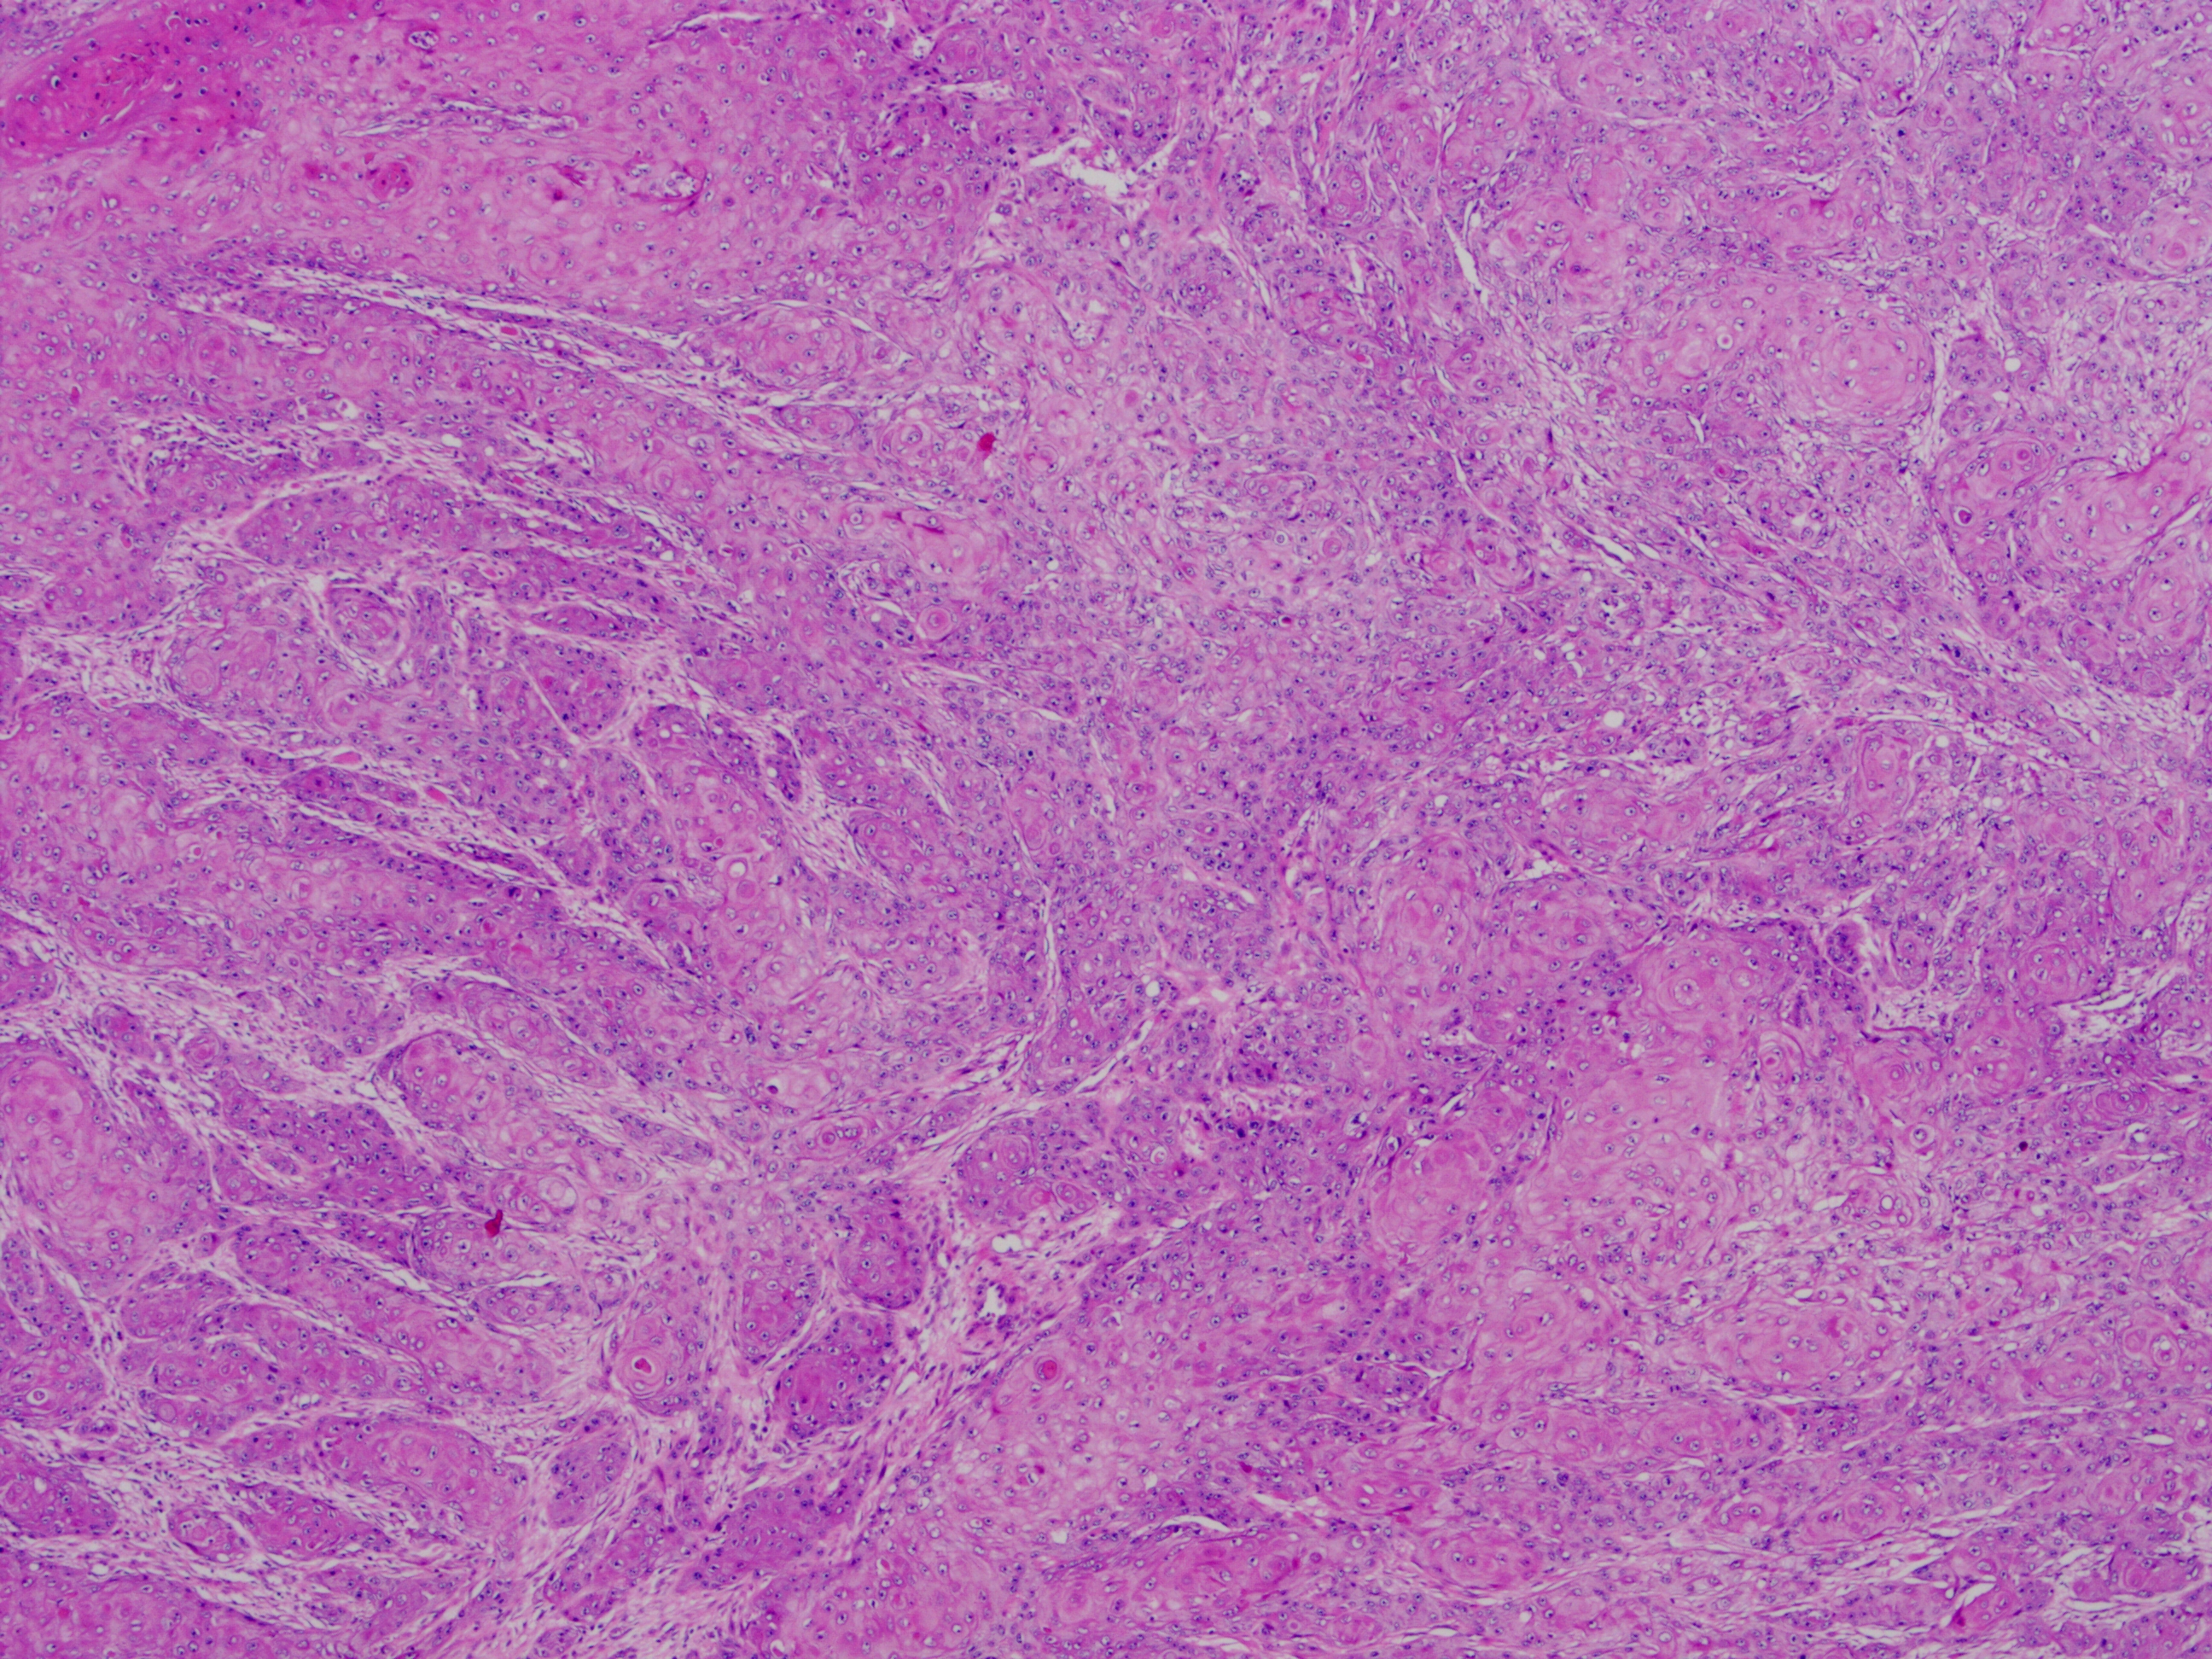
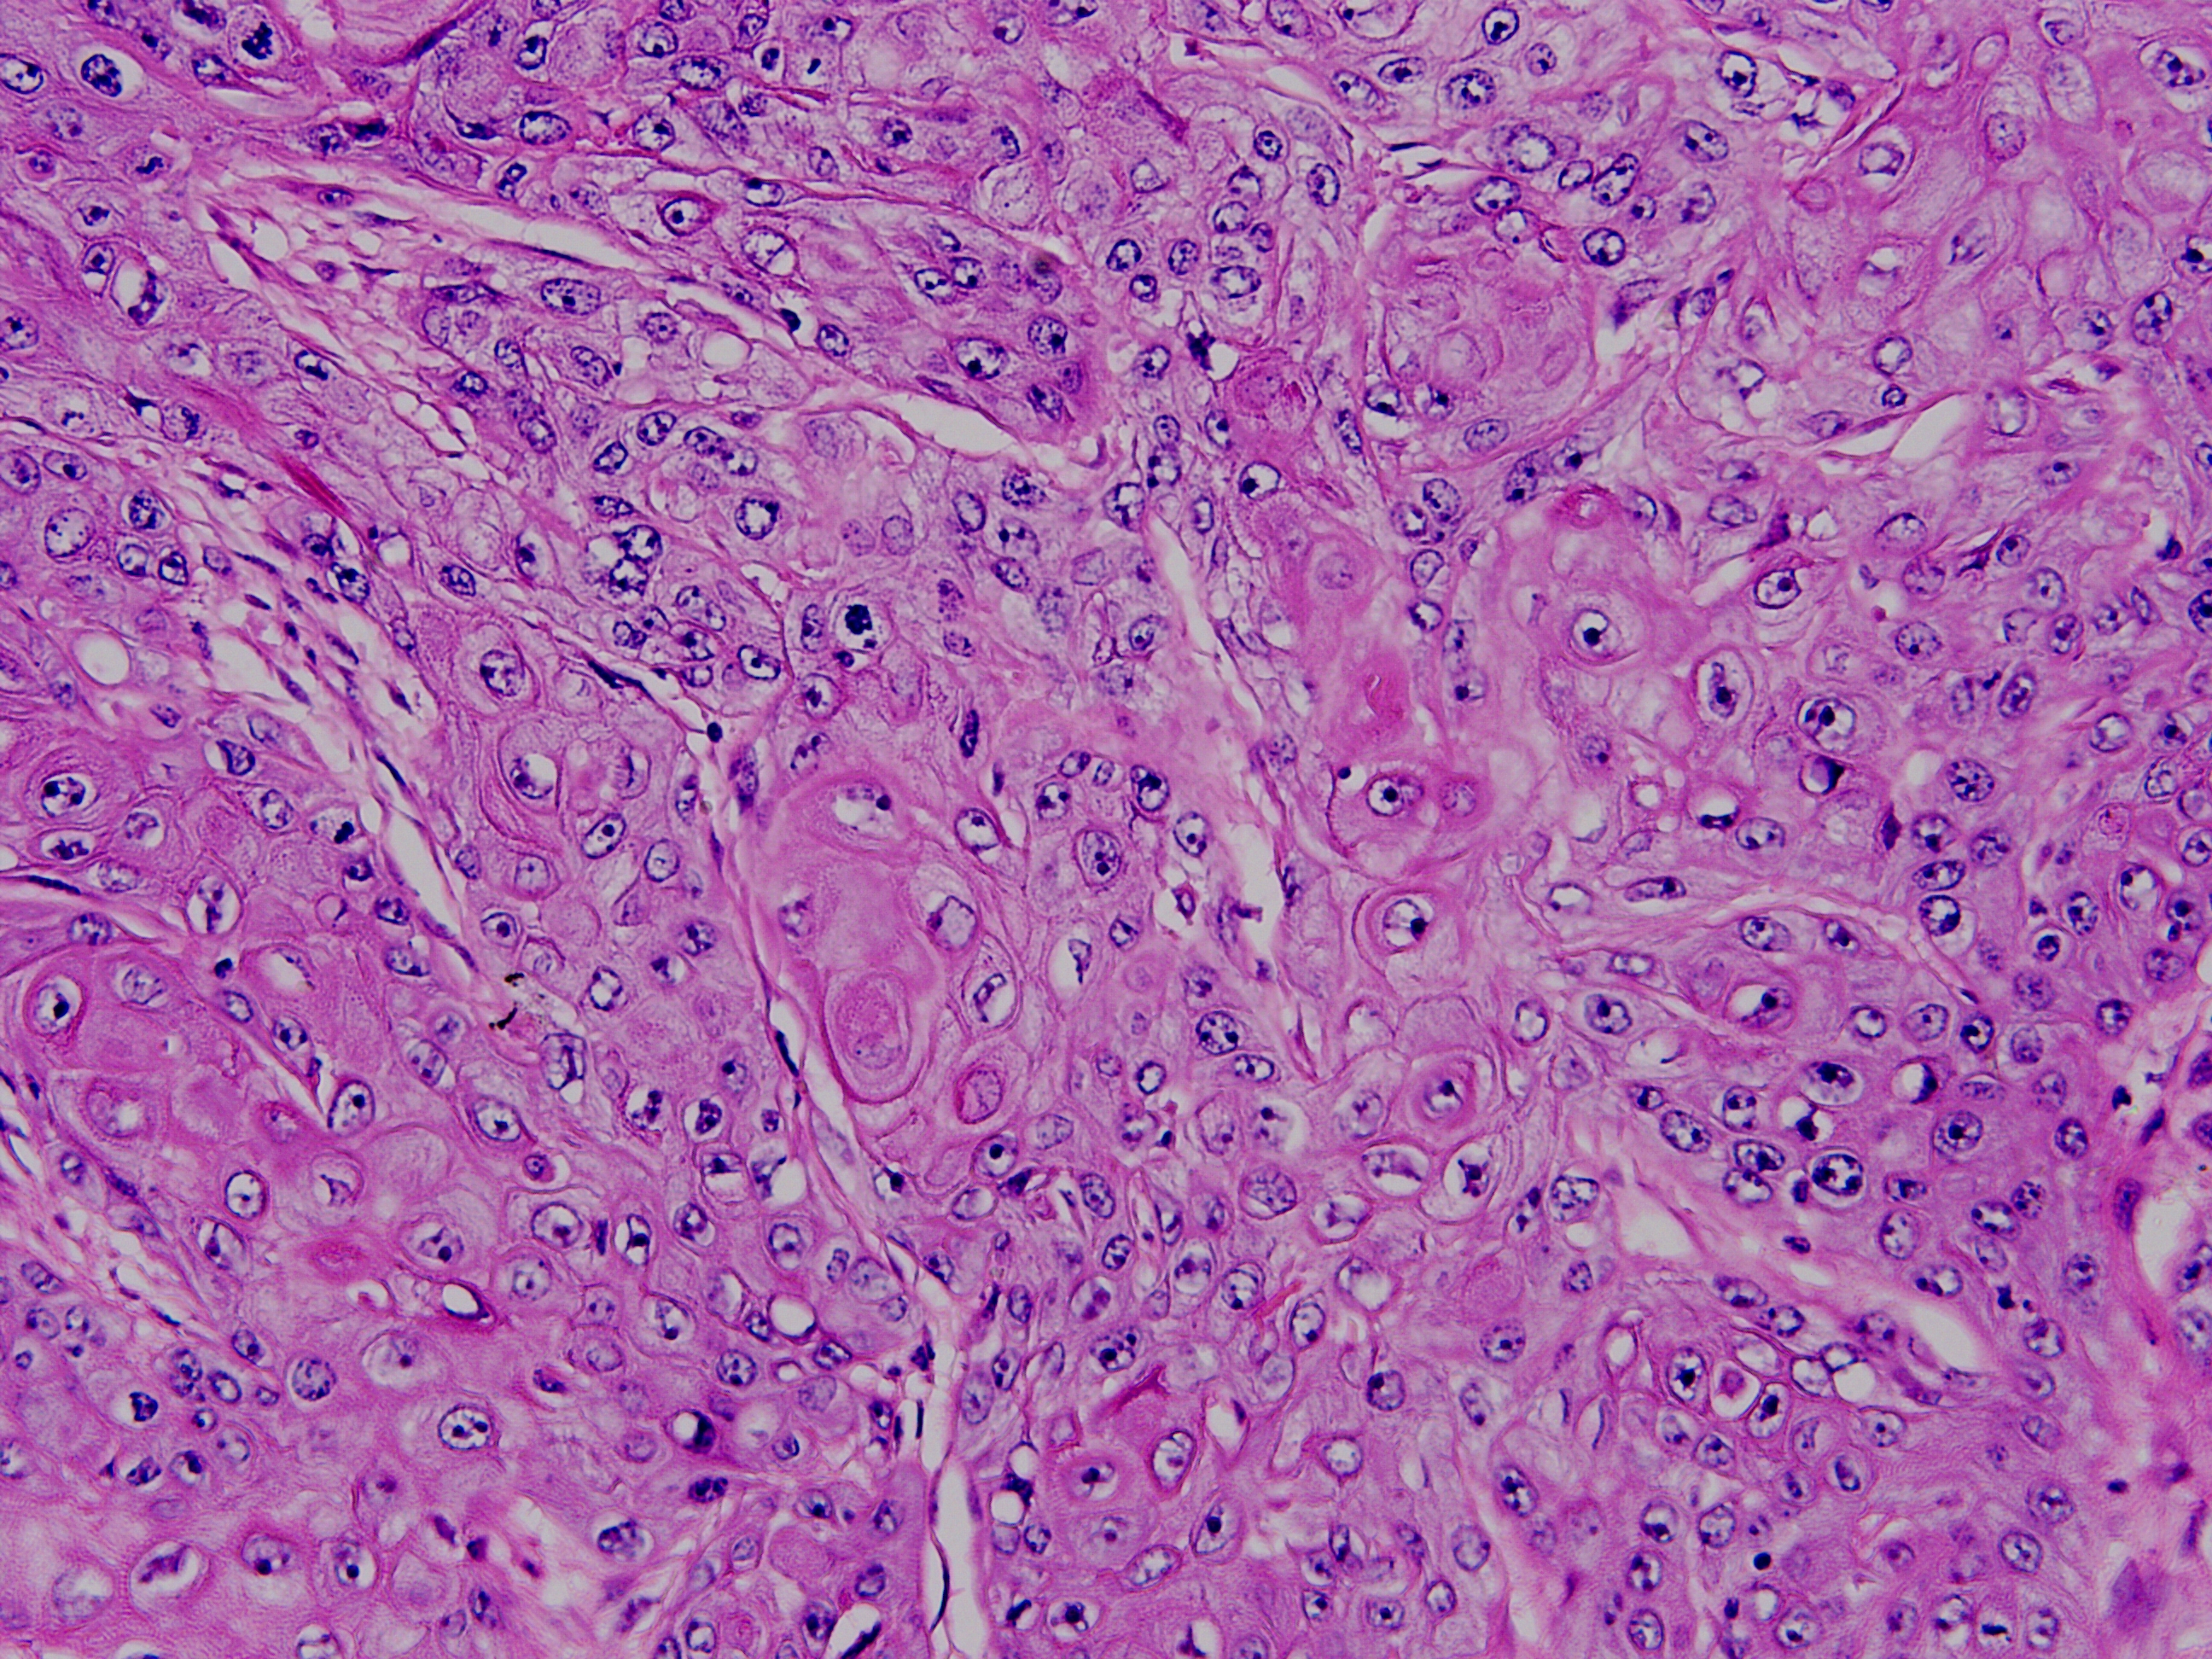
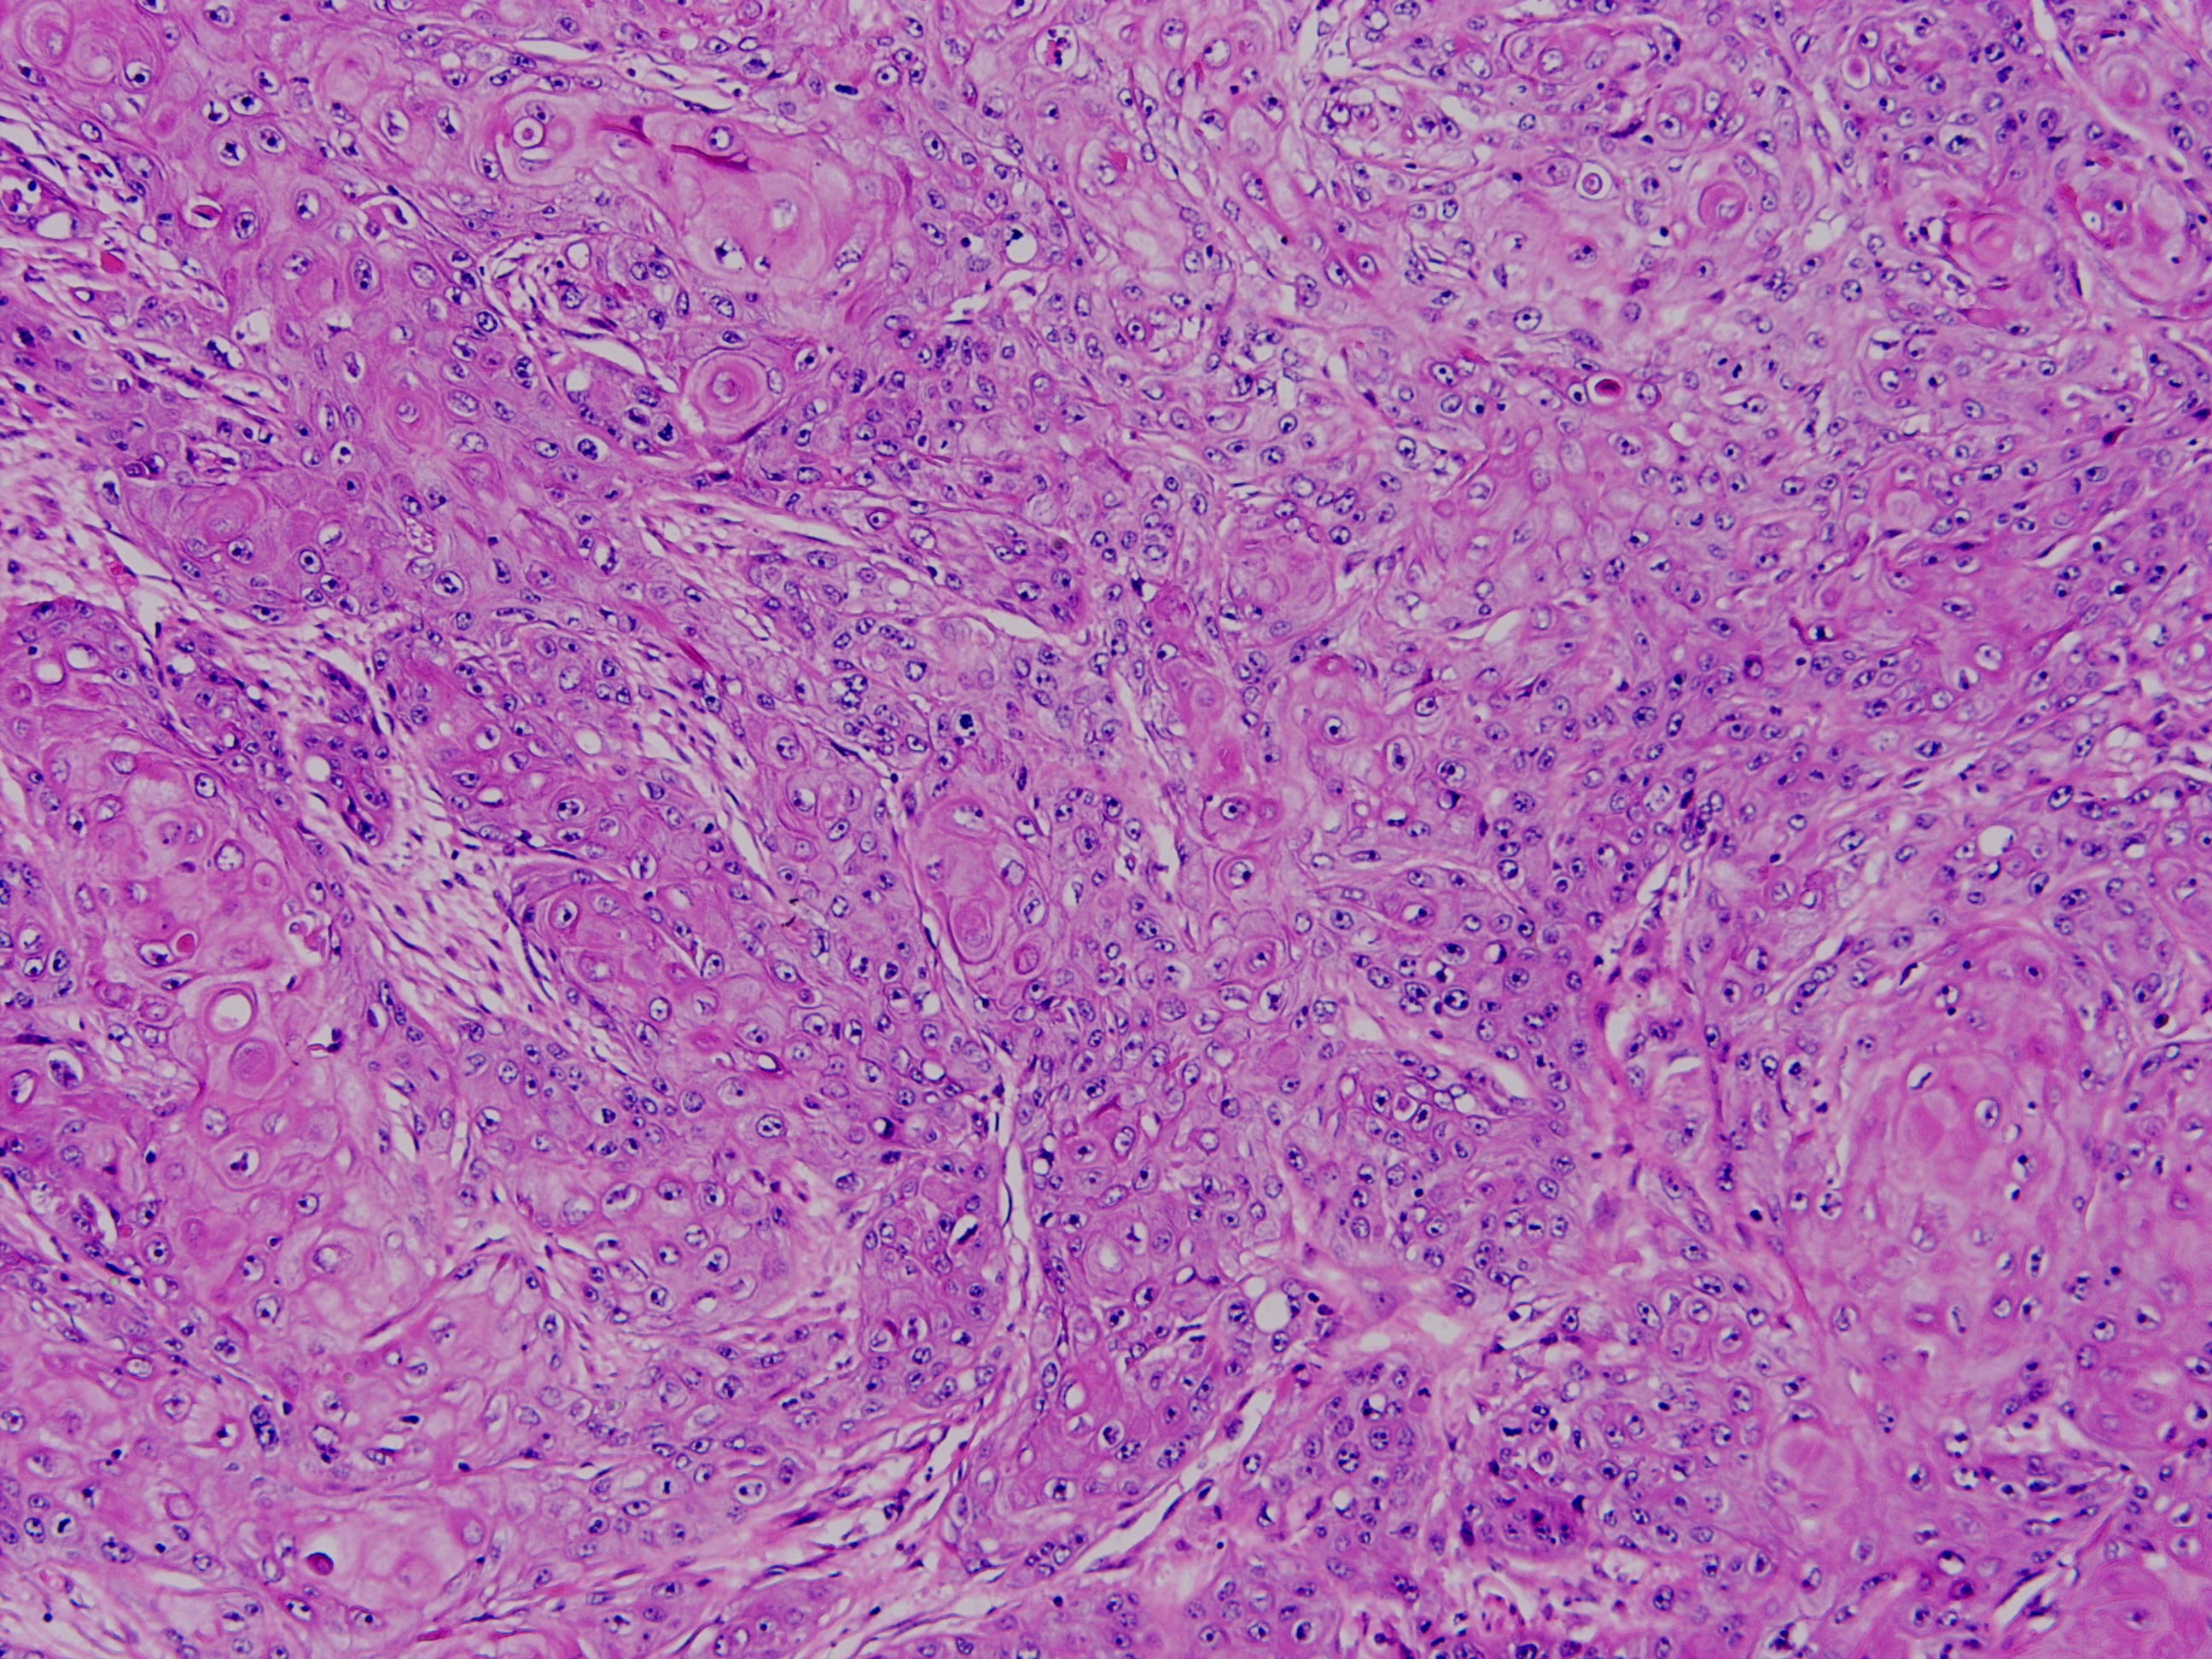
Hematoxylin and eosin section from the buccal mucosa, with the center of the lesion photographed through the microscope at ×40, ×200 and ×100, in that order.
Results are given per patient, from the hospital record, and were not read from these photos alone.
The patient's tumor was reported as oral squamous cell carcinoma, moderately differentiated. The patient's record lists lymph node metastasis. The record does not list perineural invasion or vascular invasion. The surgical margin was recorded as clear of tumor.